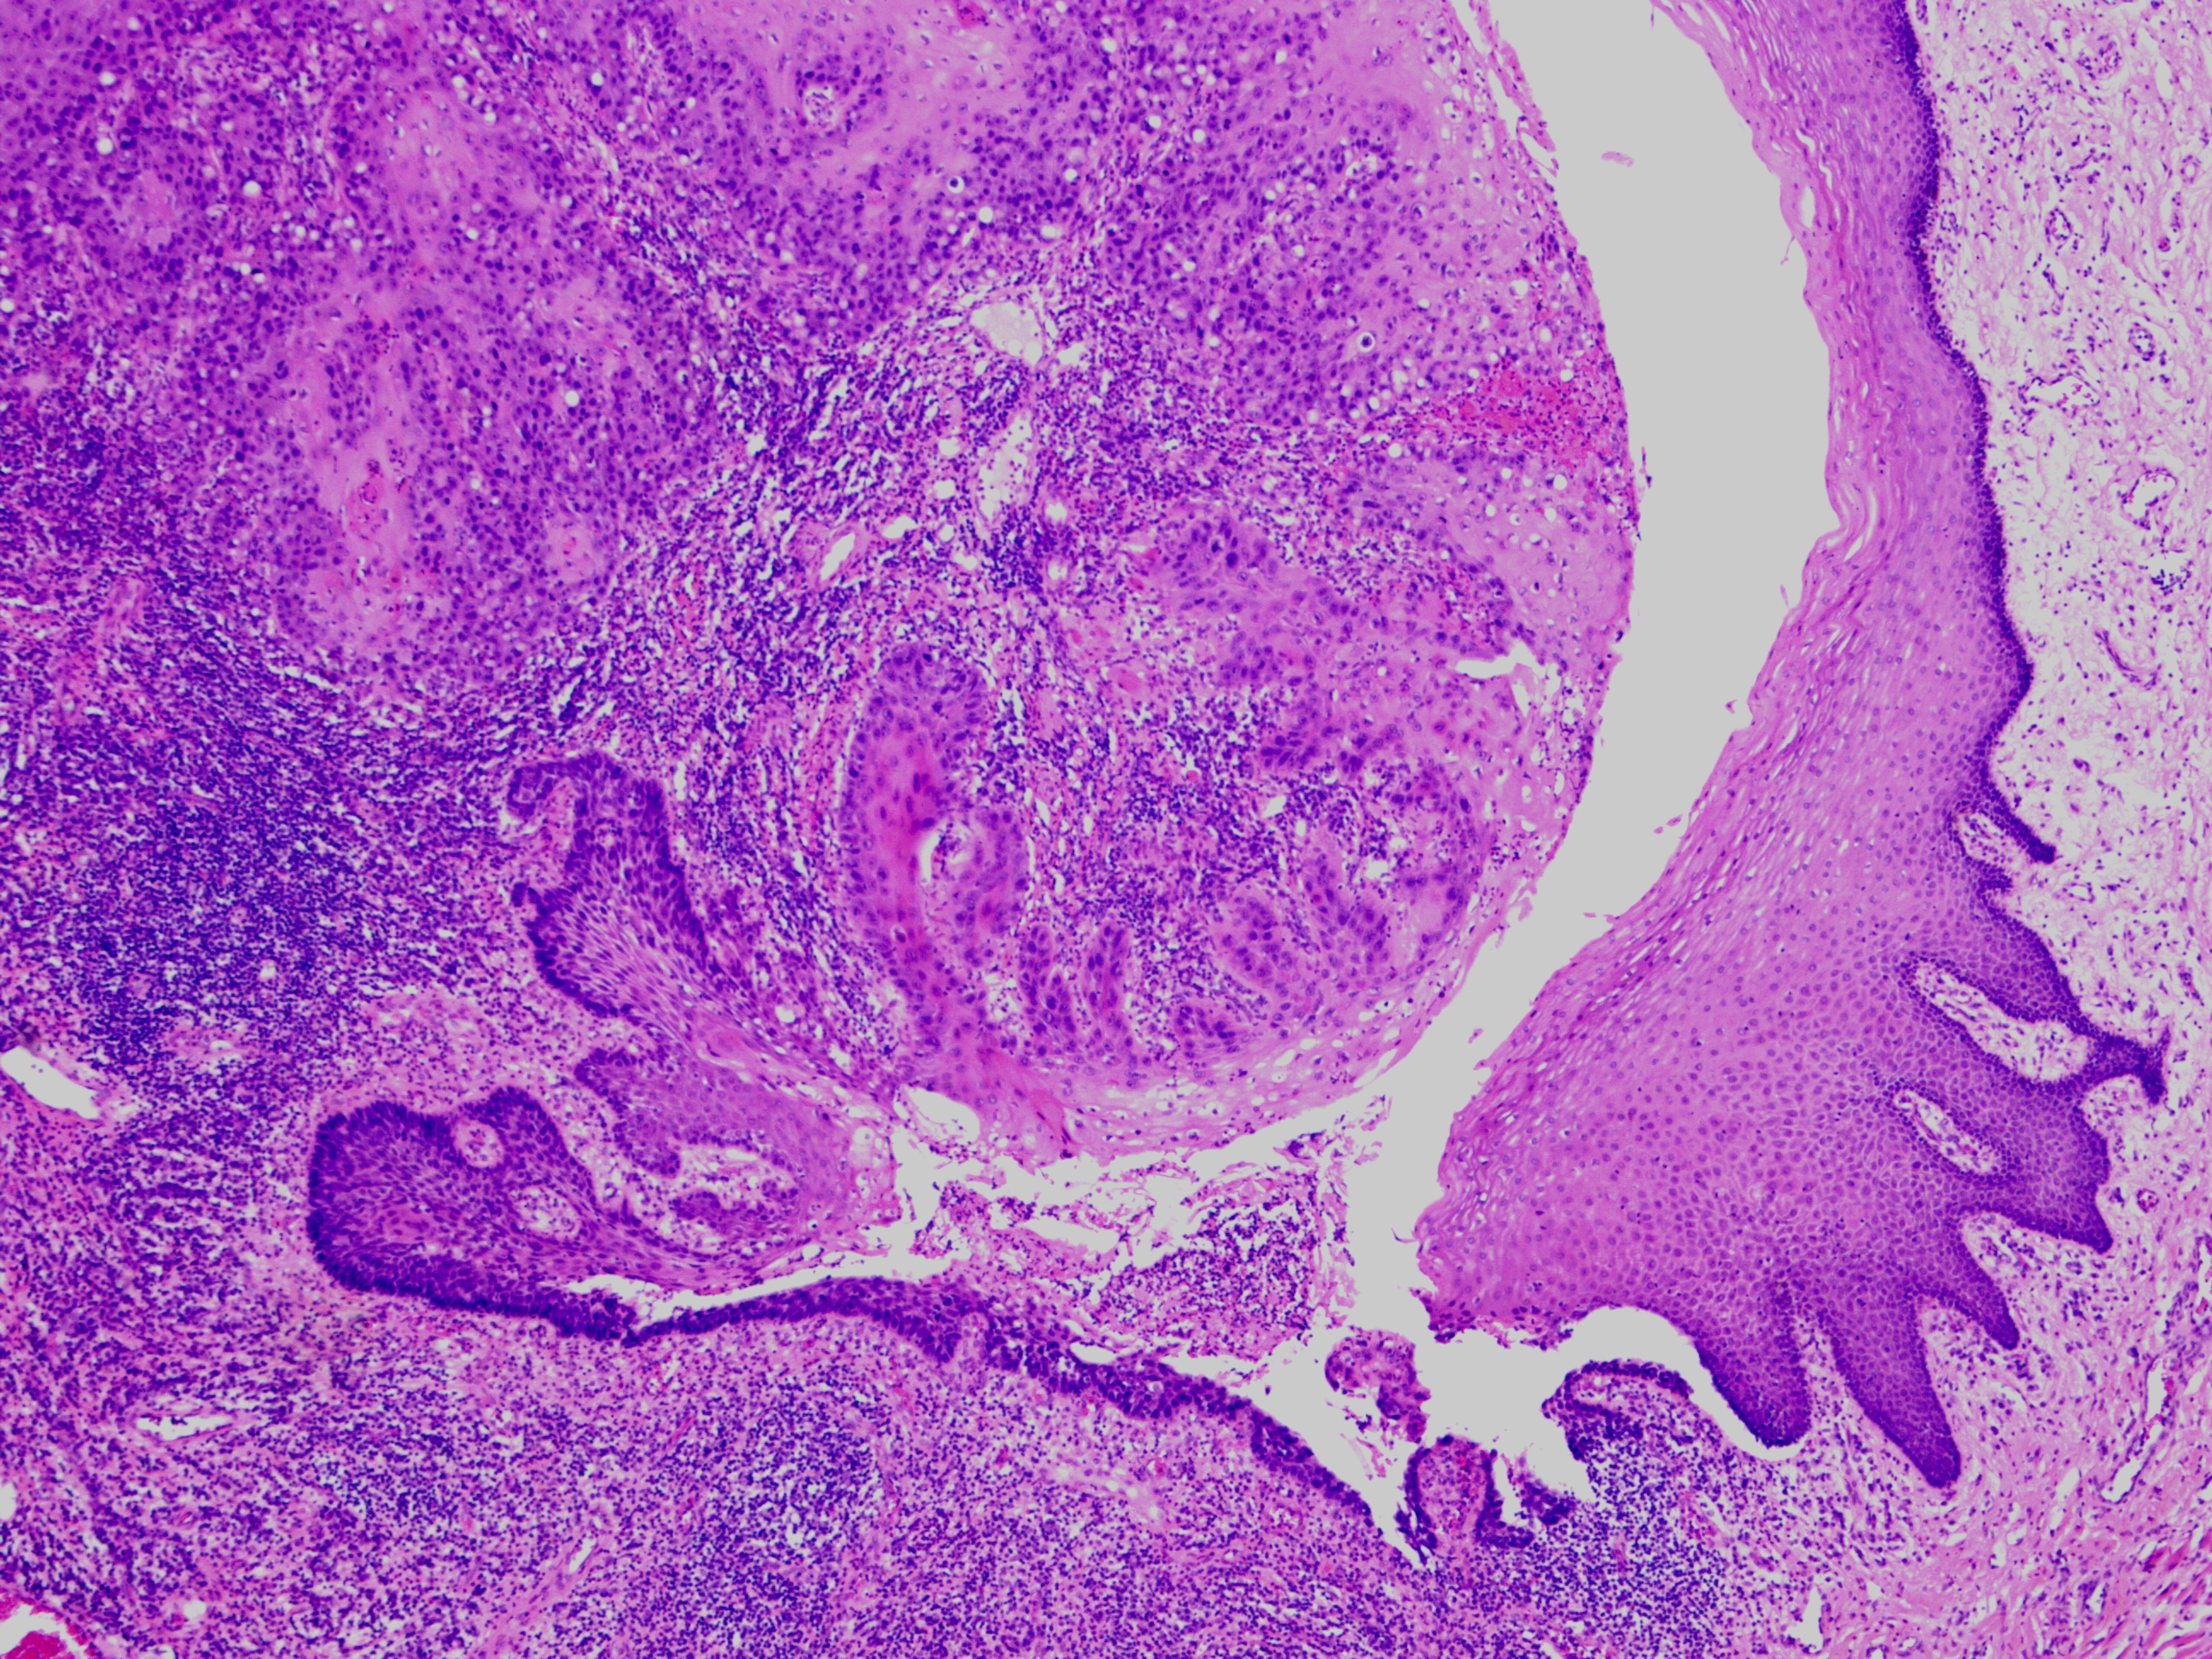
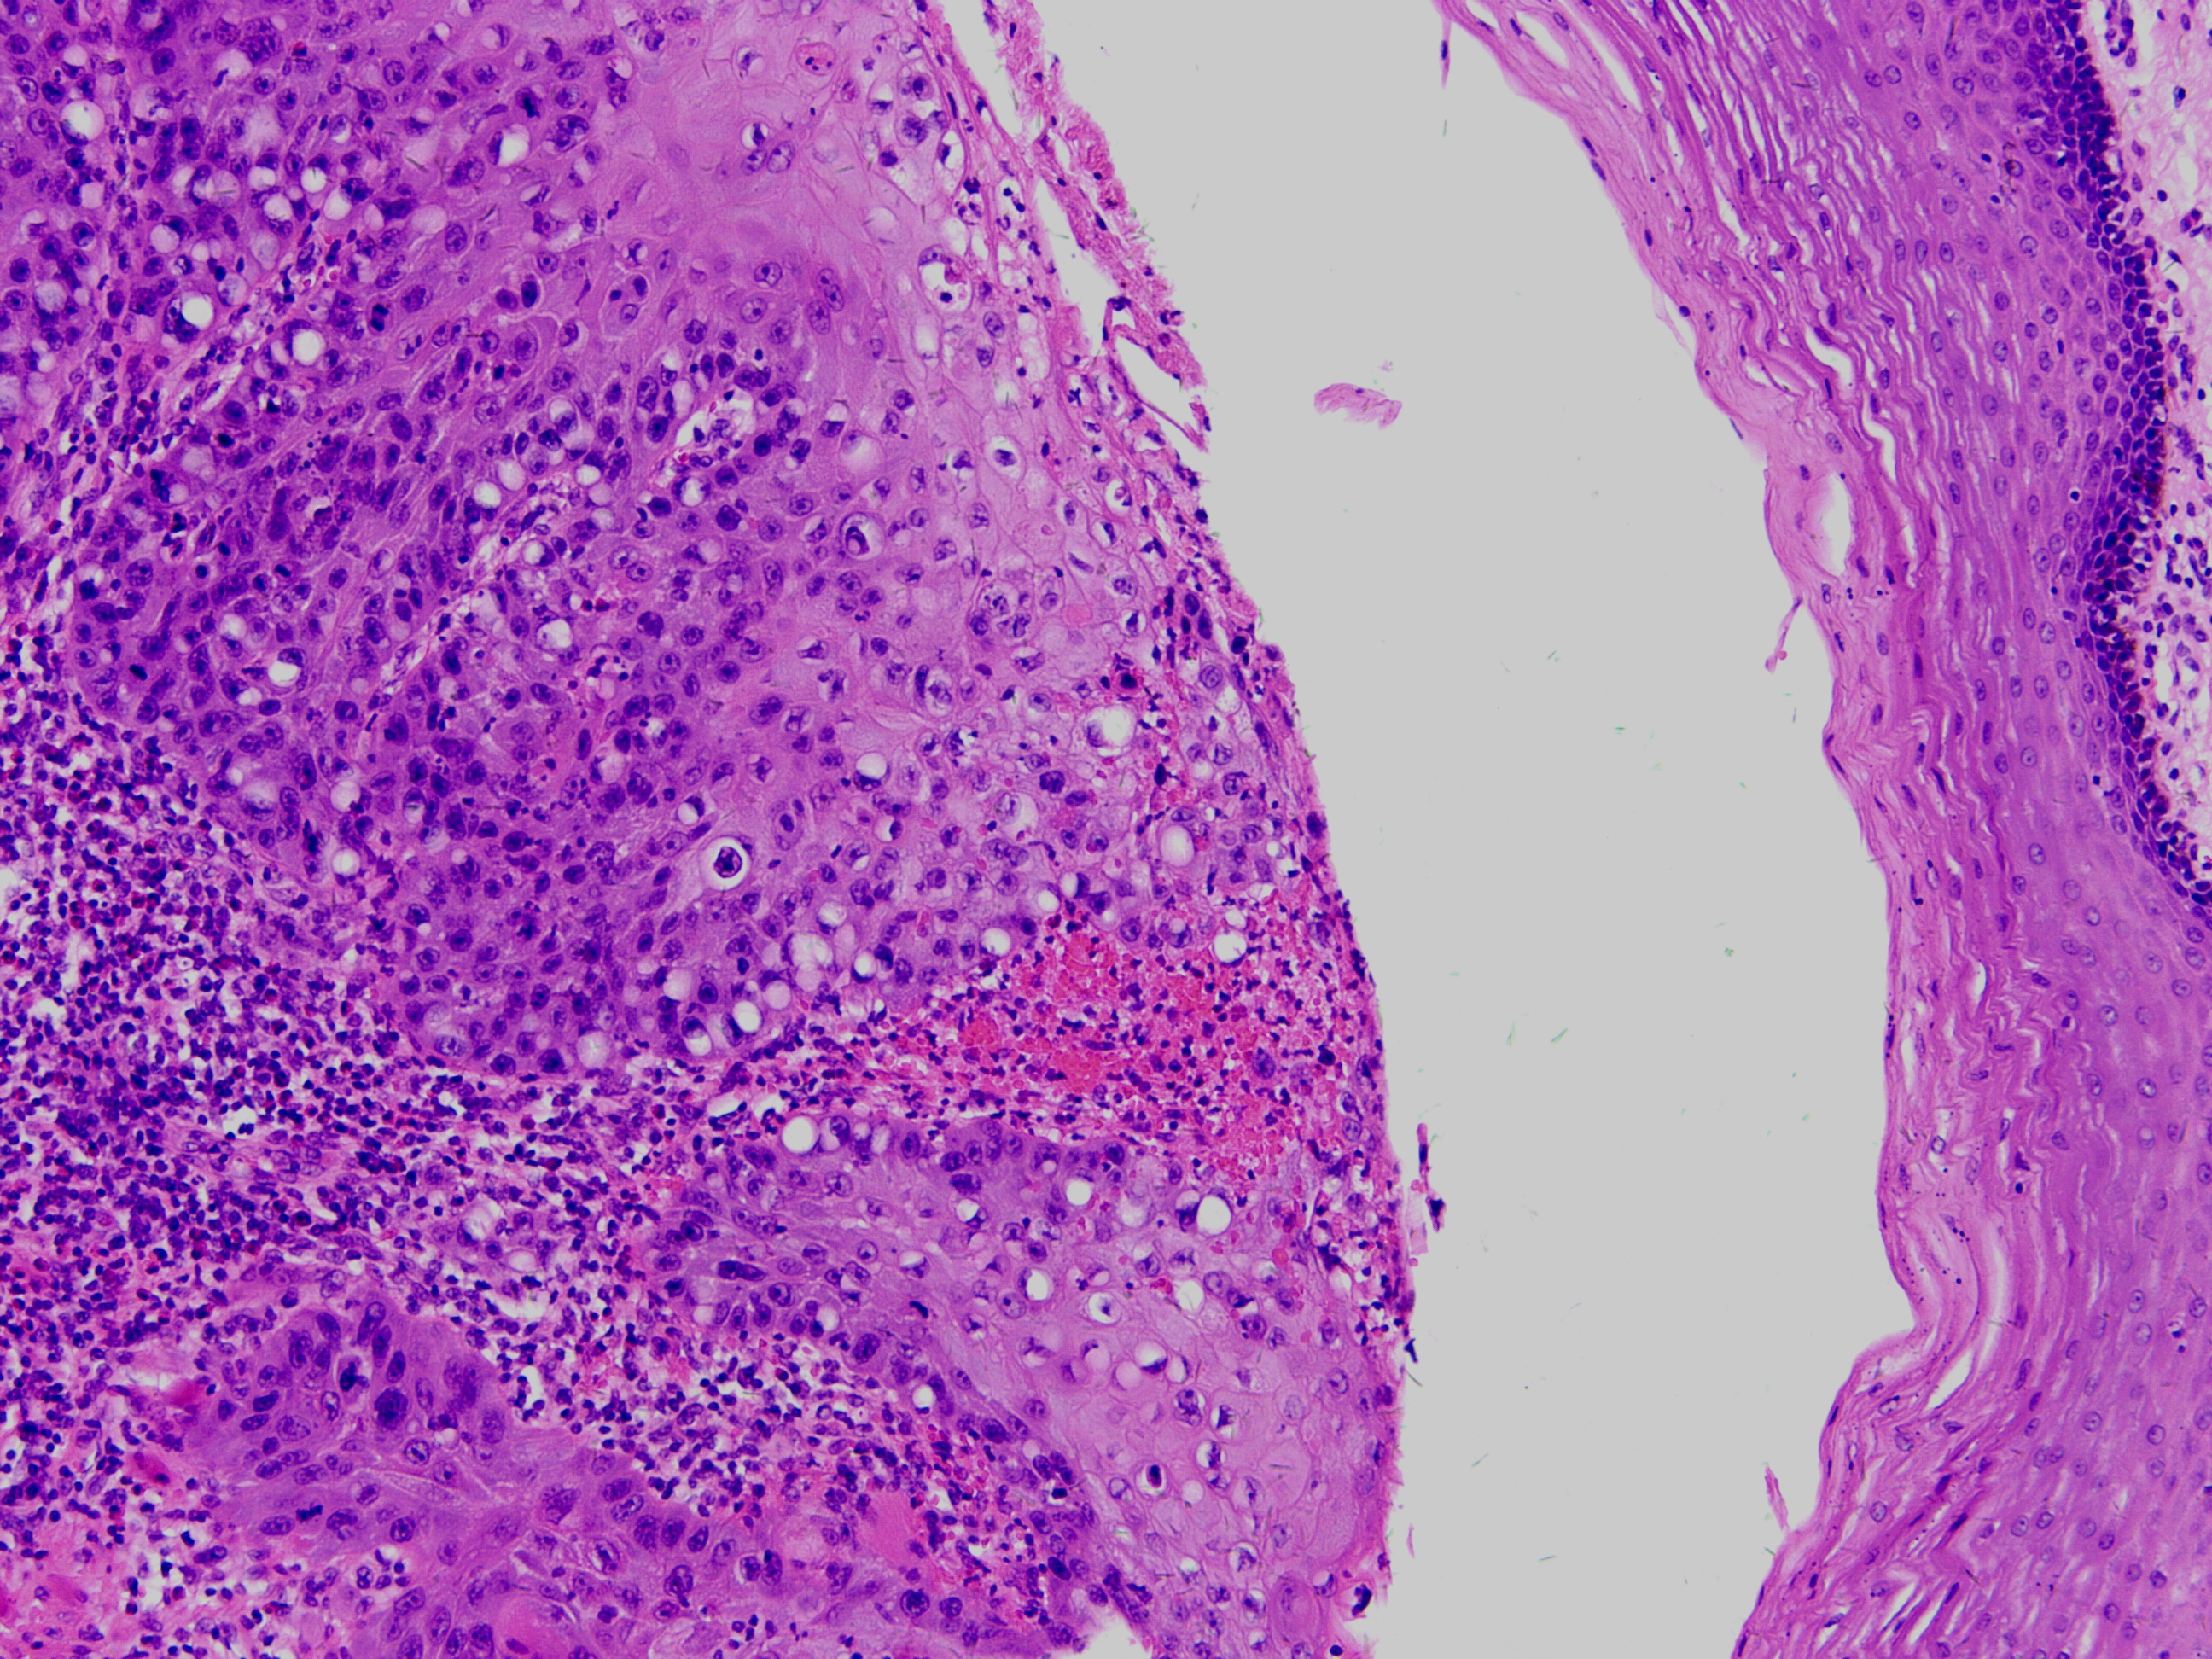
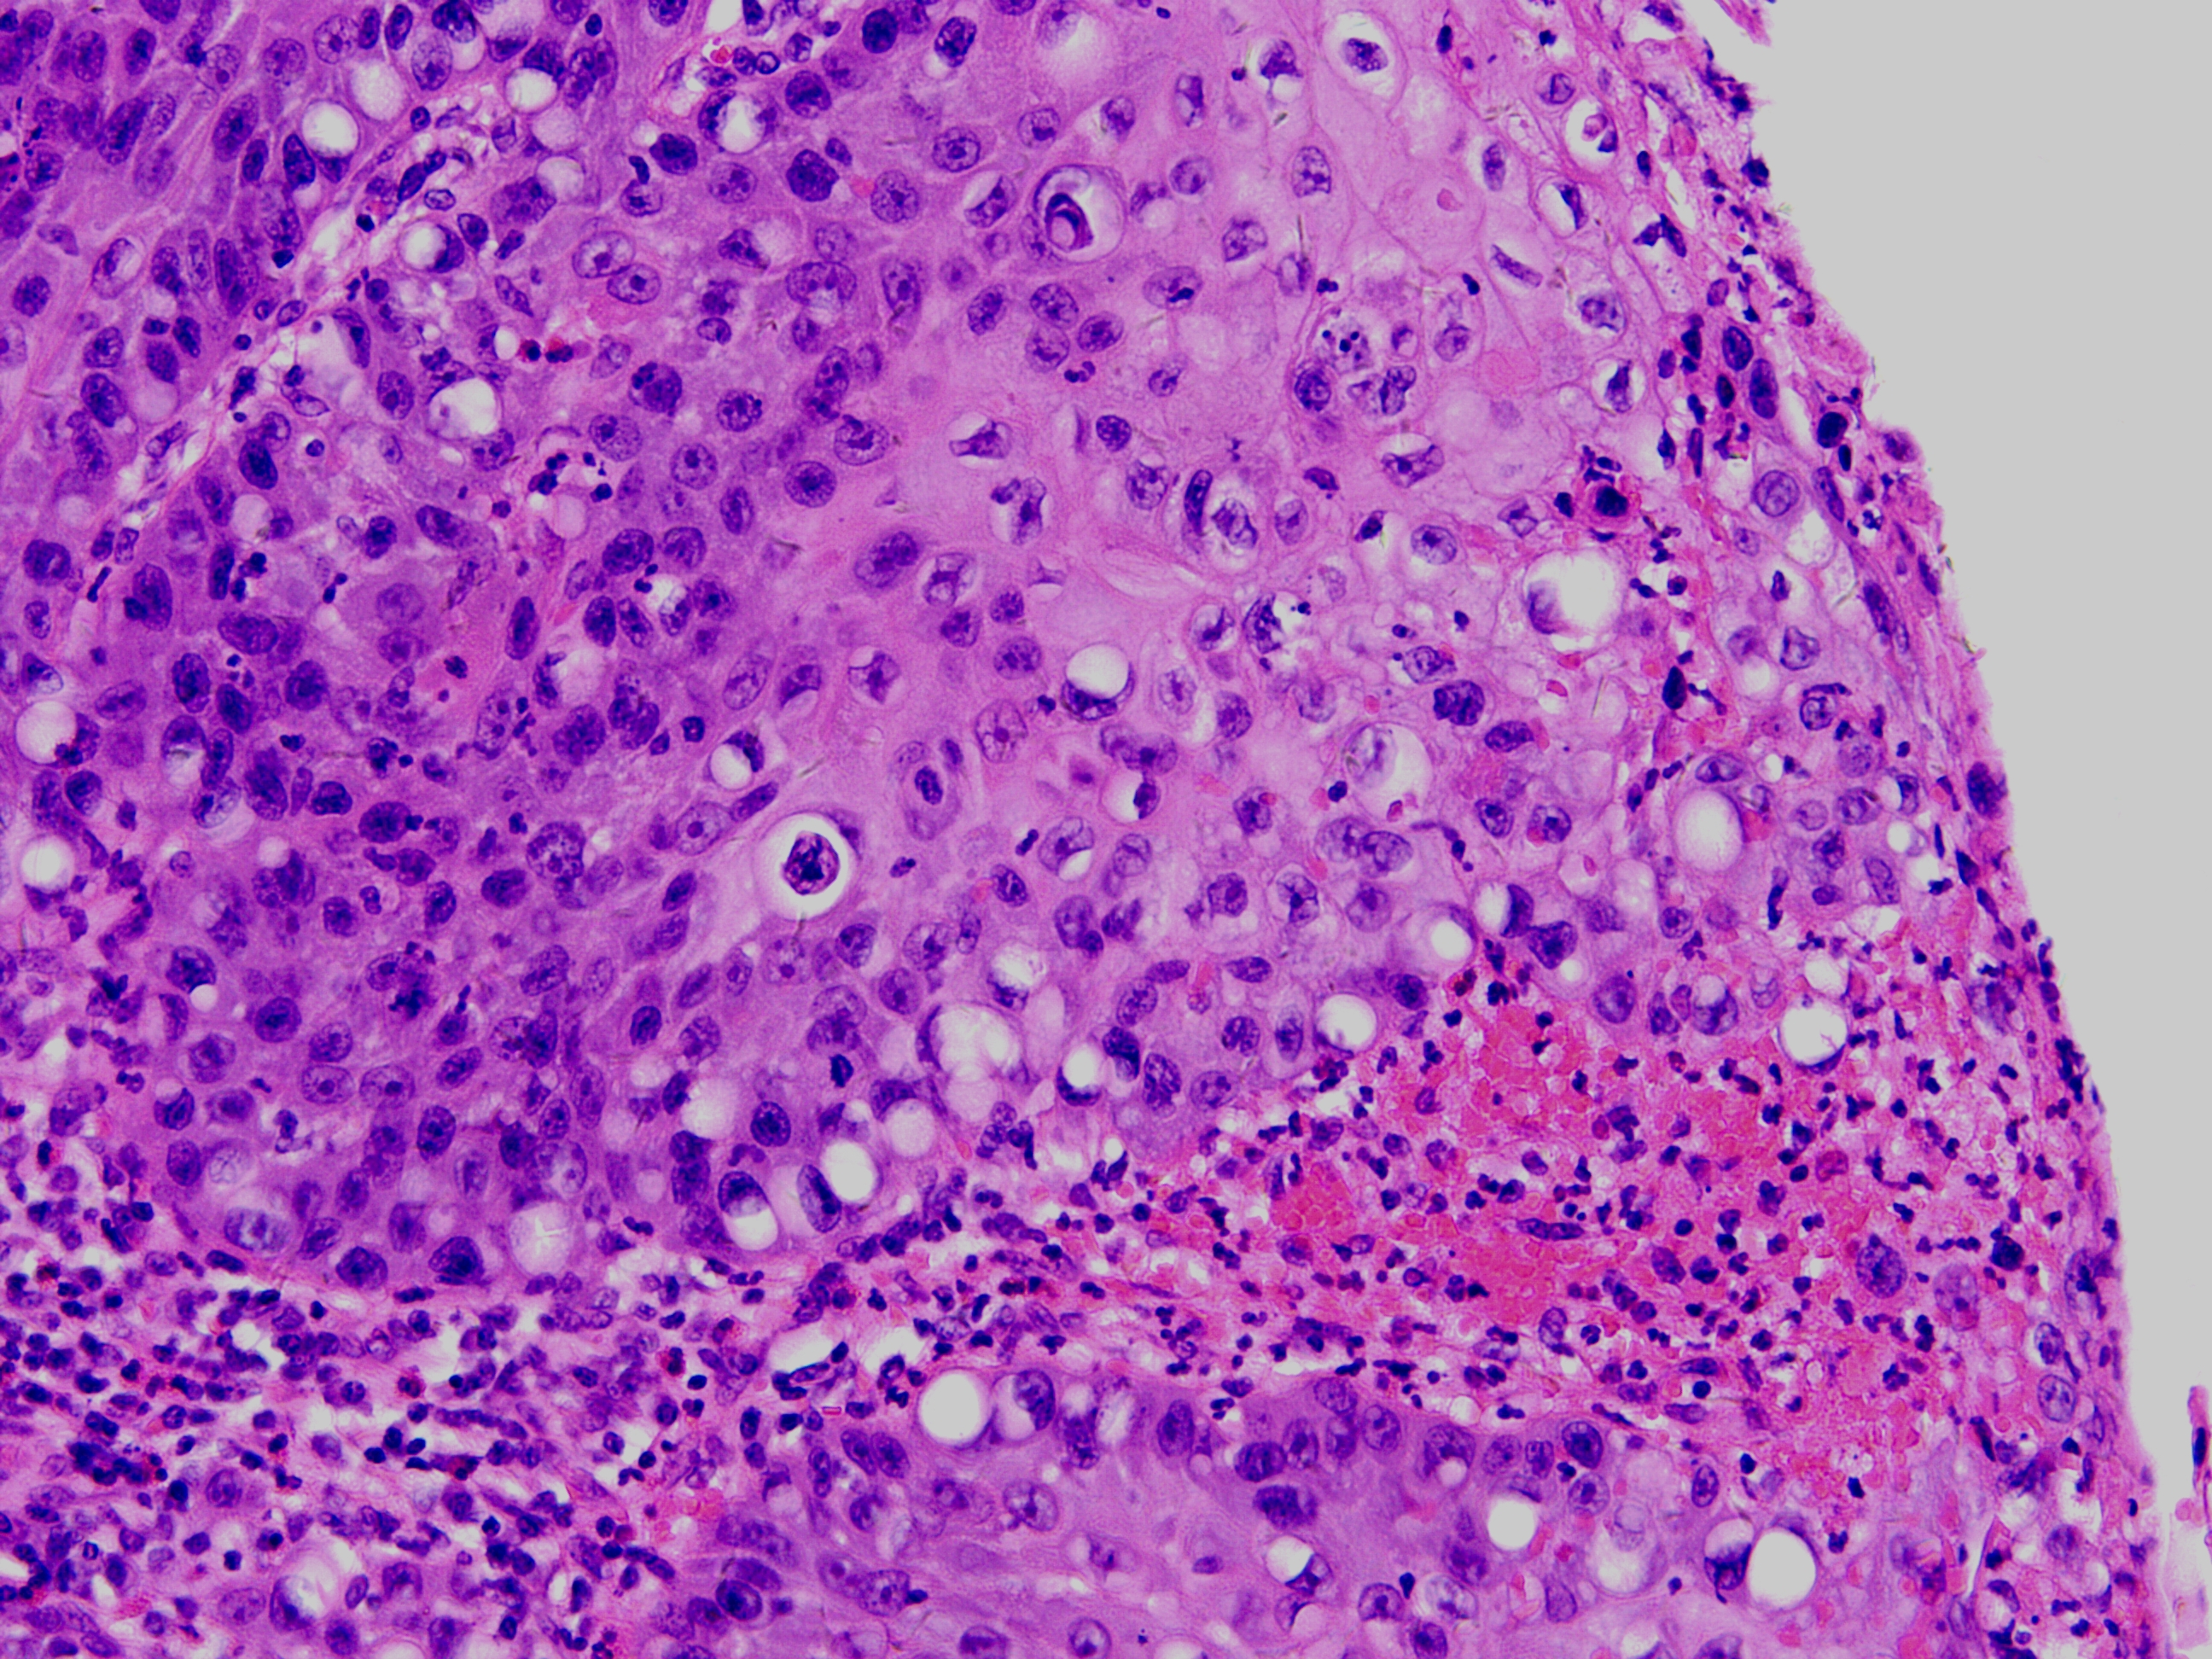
Hematoxylin and eosin section from the tongue, with the tumor photographed through the microscope at original magnifications of x40, x100 and x200, in that order.
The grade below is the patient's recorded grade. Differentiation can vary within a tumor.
Diagnosis: squamous cell carcinoma
Differentiation: moderately differentiated